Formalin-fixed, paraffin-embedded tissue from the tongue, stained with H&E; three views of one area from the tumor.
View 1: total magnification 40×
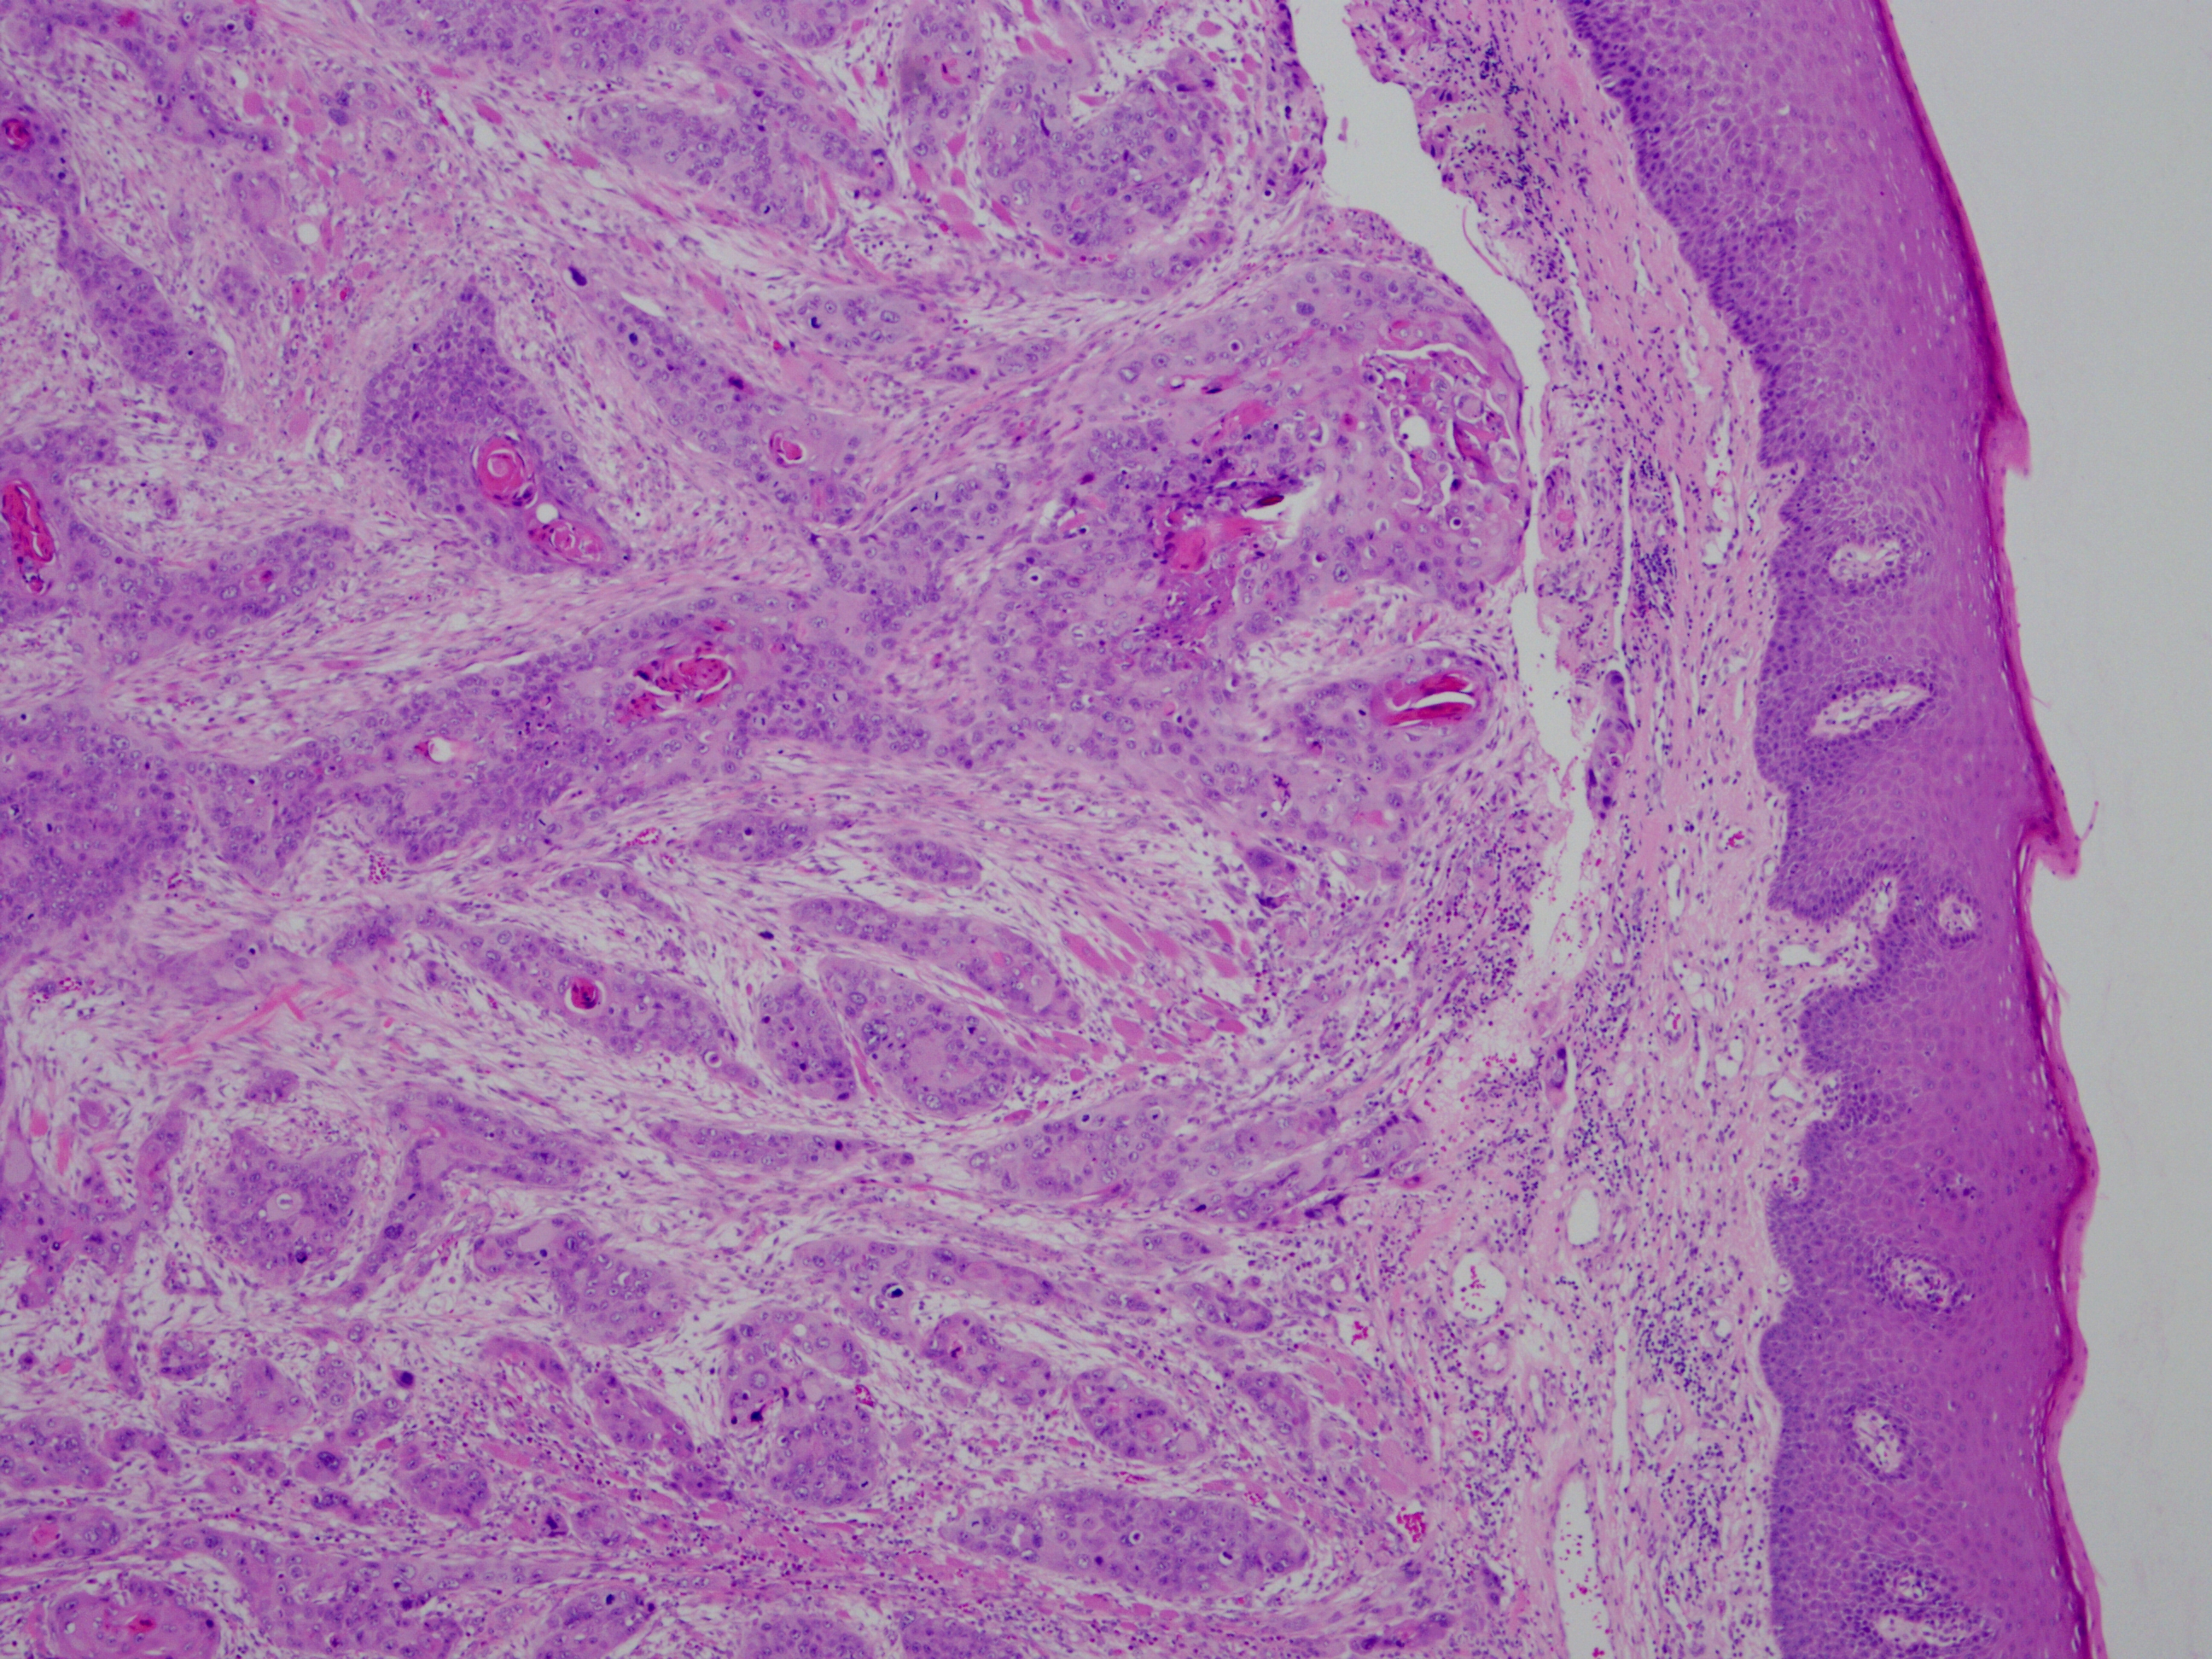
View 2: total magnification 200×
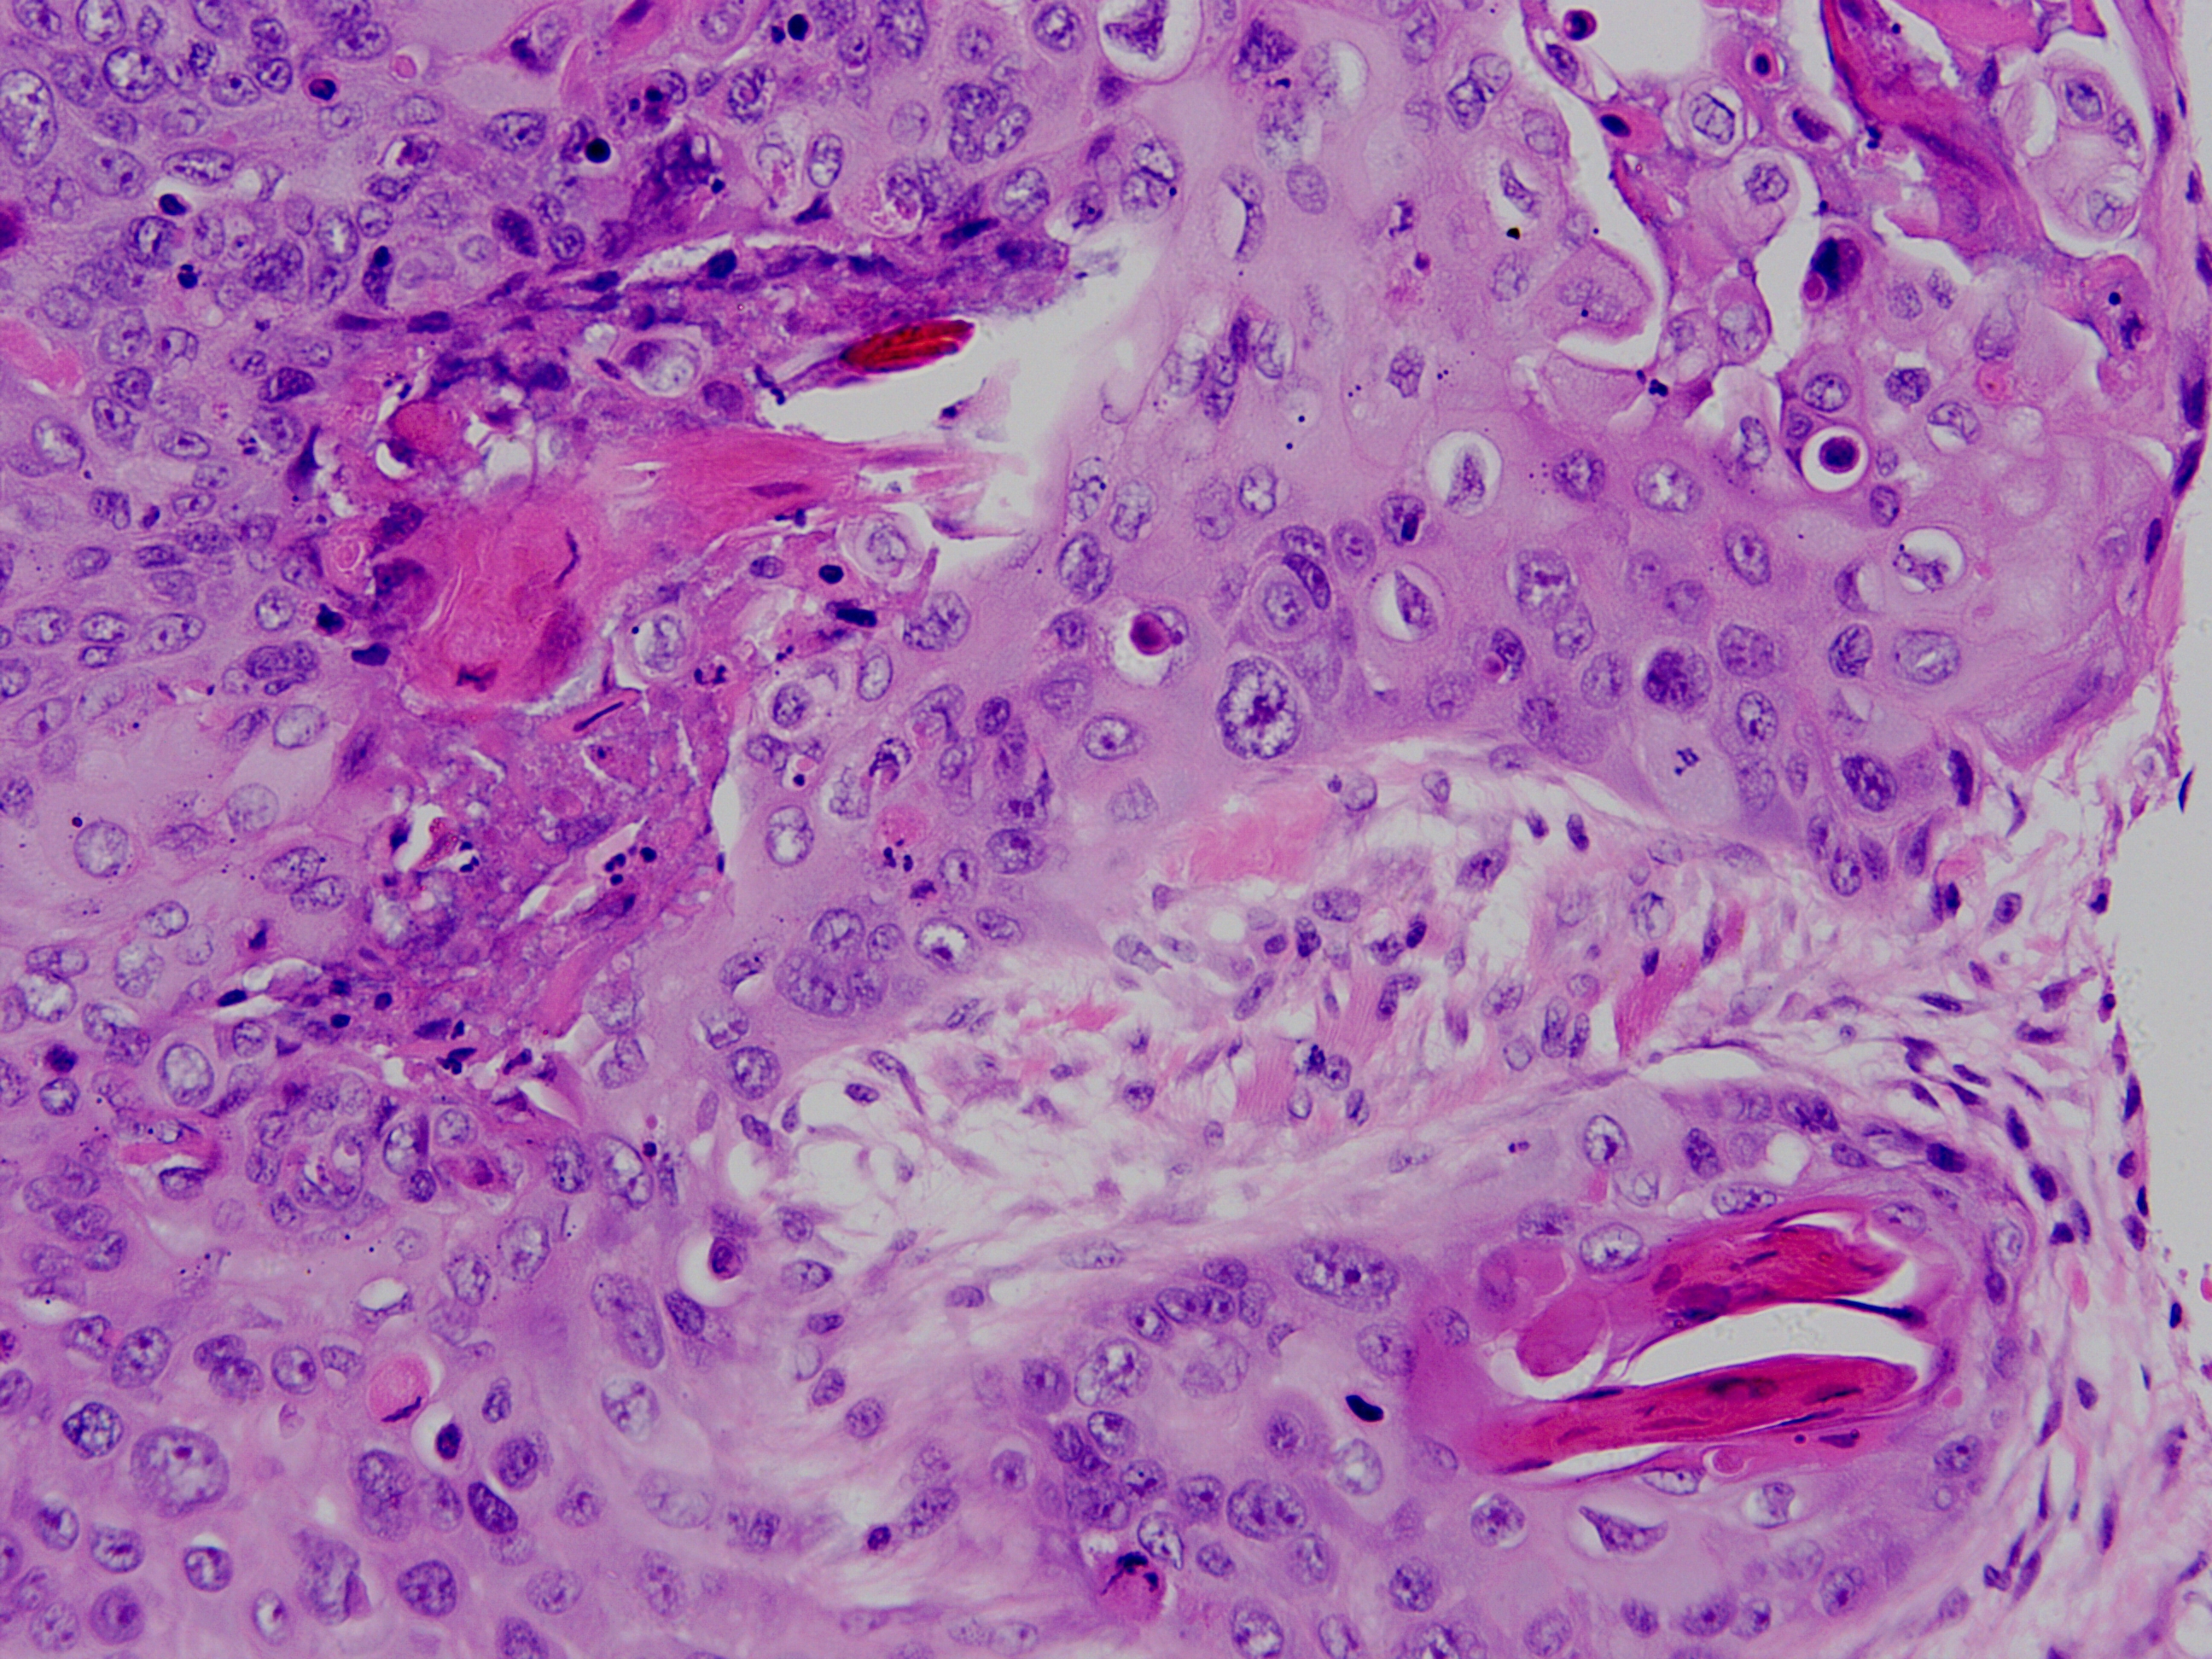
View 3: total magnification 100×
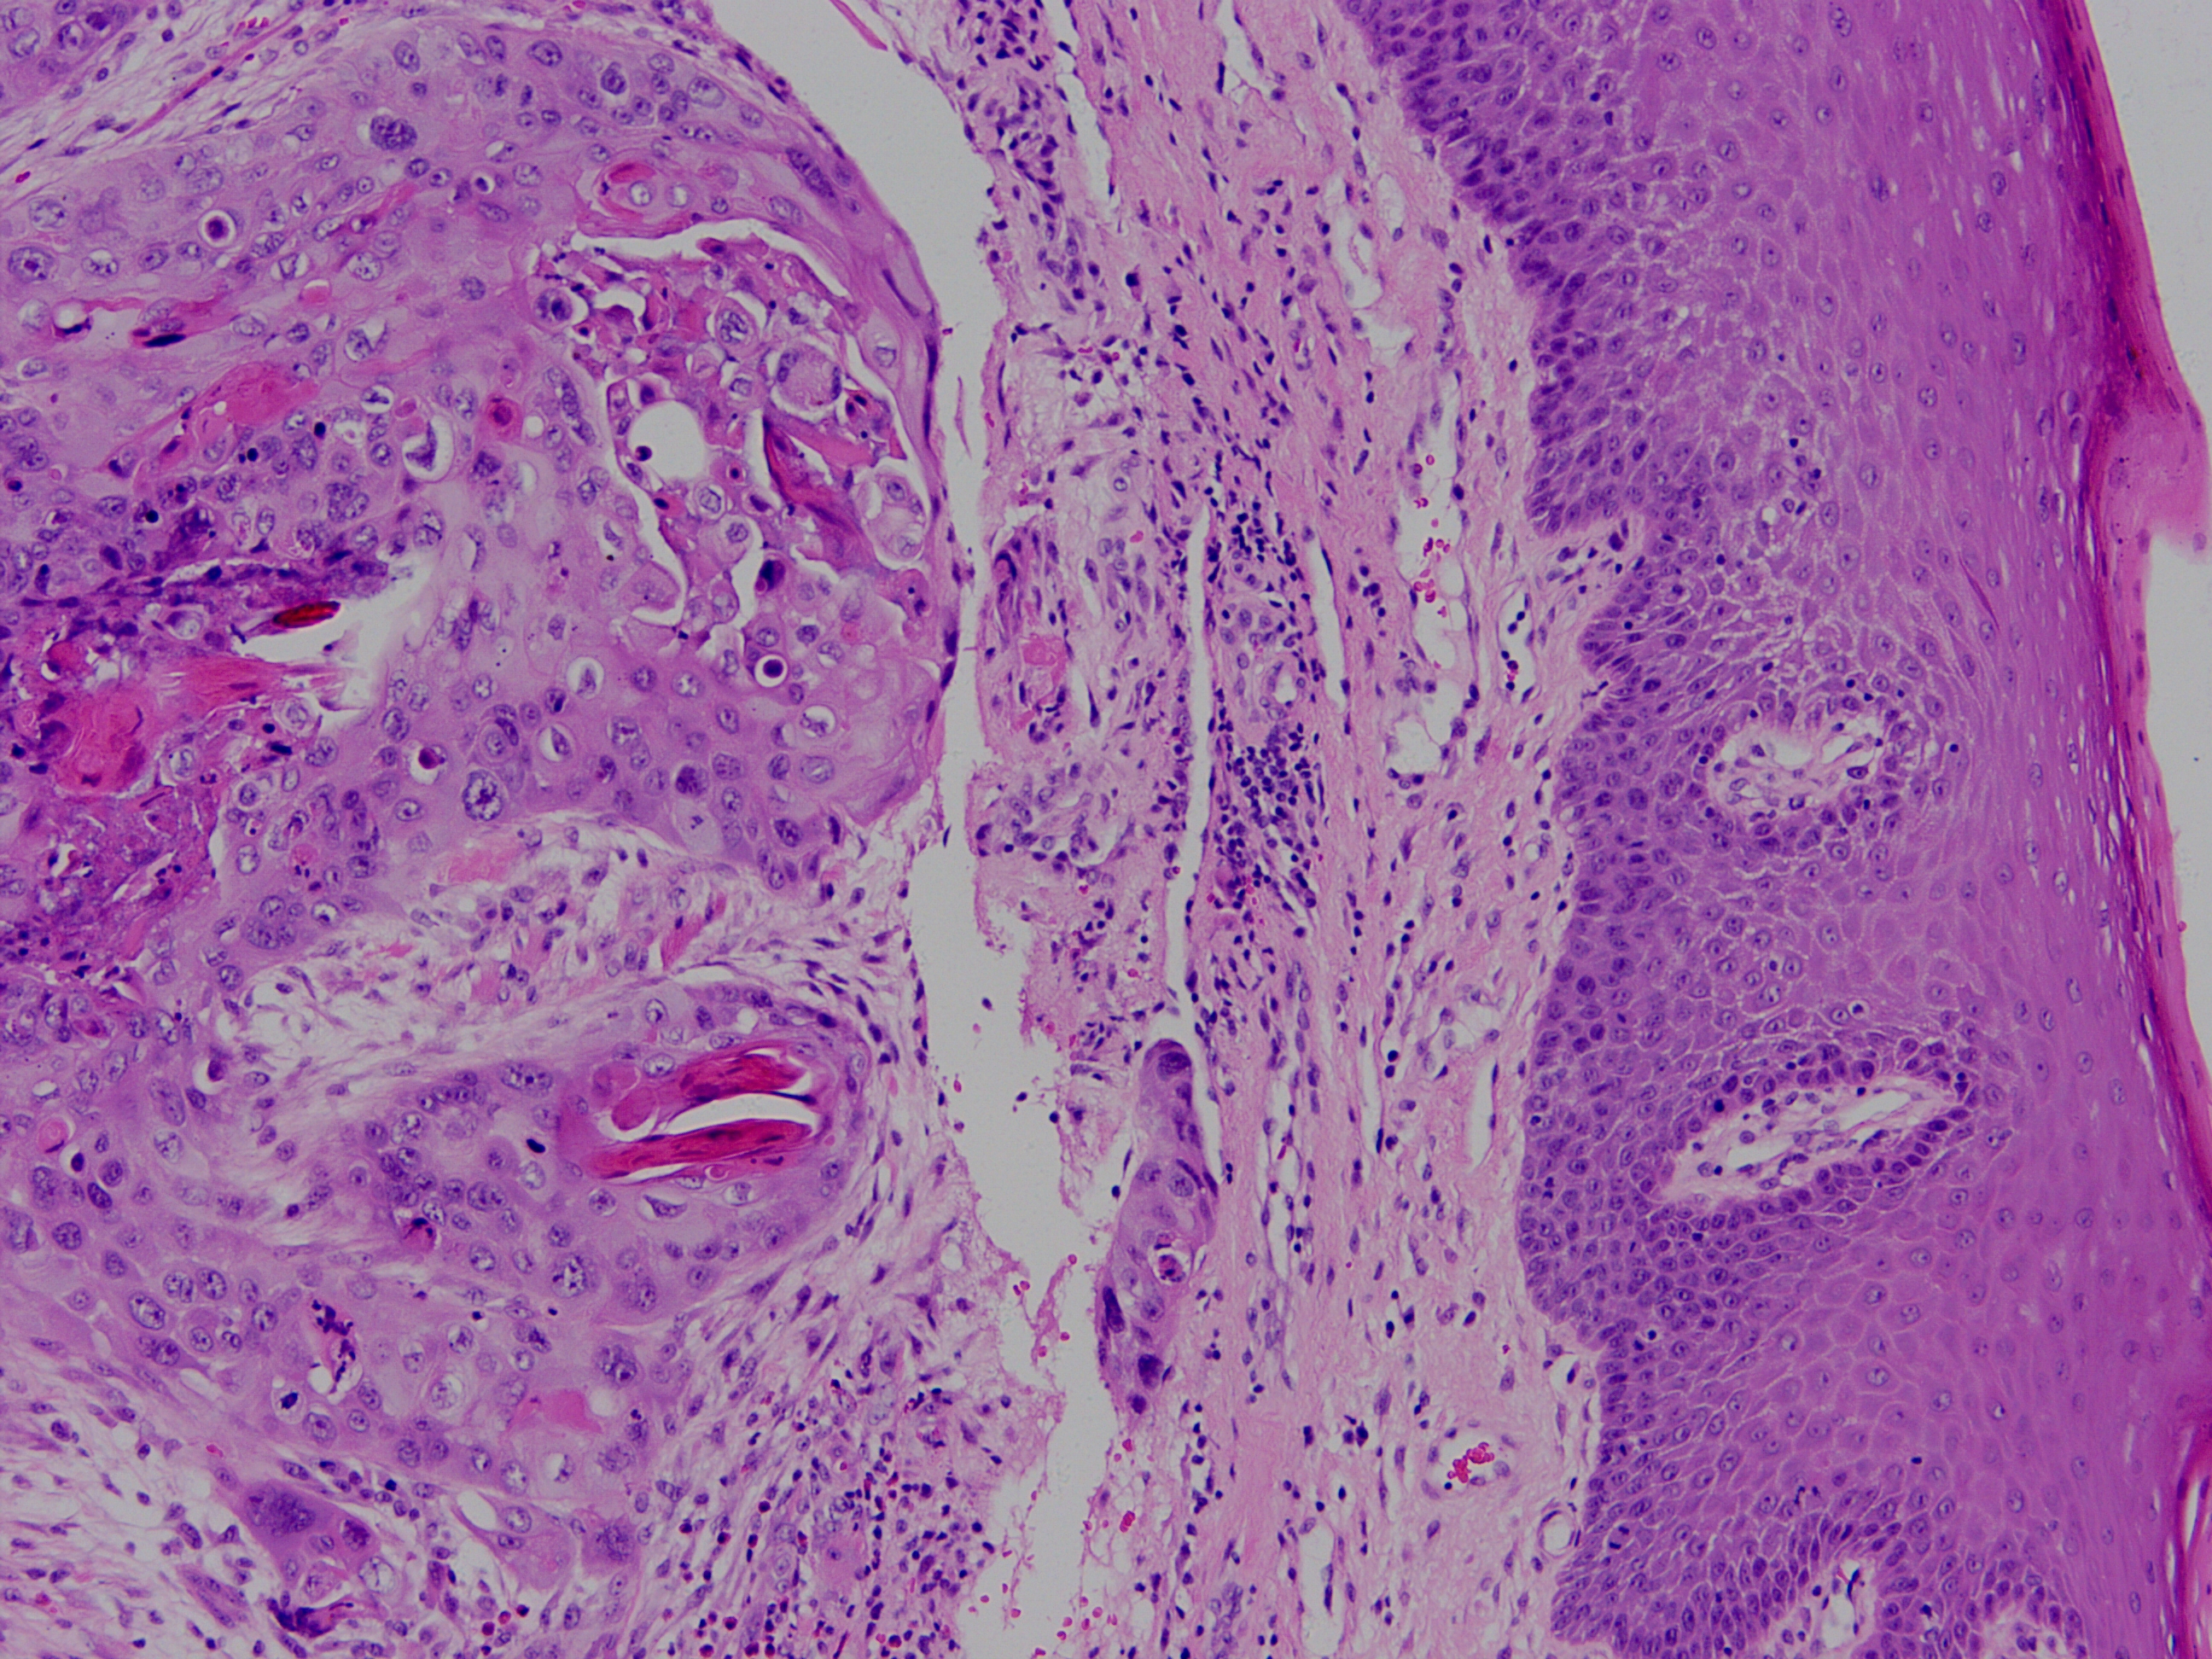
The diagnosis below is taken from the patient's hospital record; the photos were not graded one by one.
Diagnosis: oral squamous cell carcinoma
Tumor differentiation: moderately differentiated